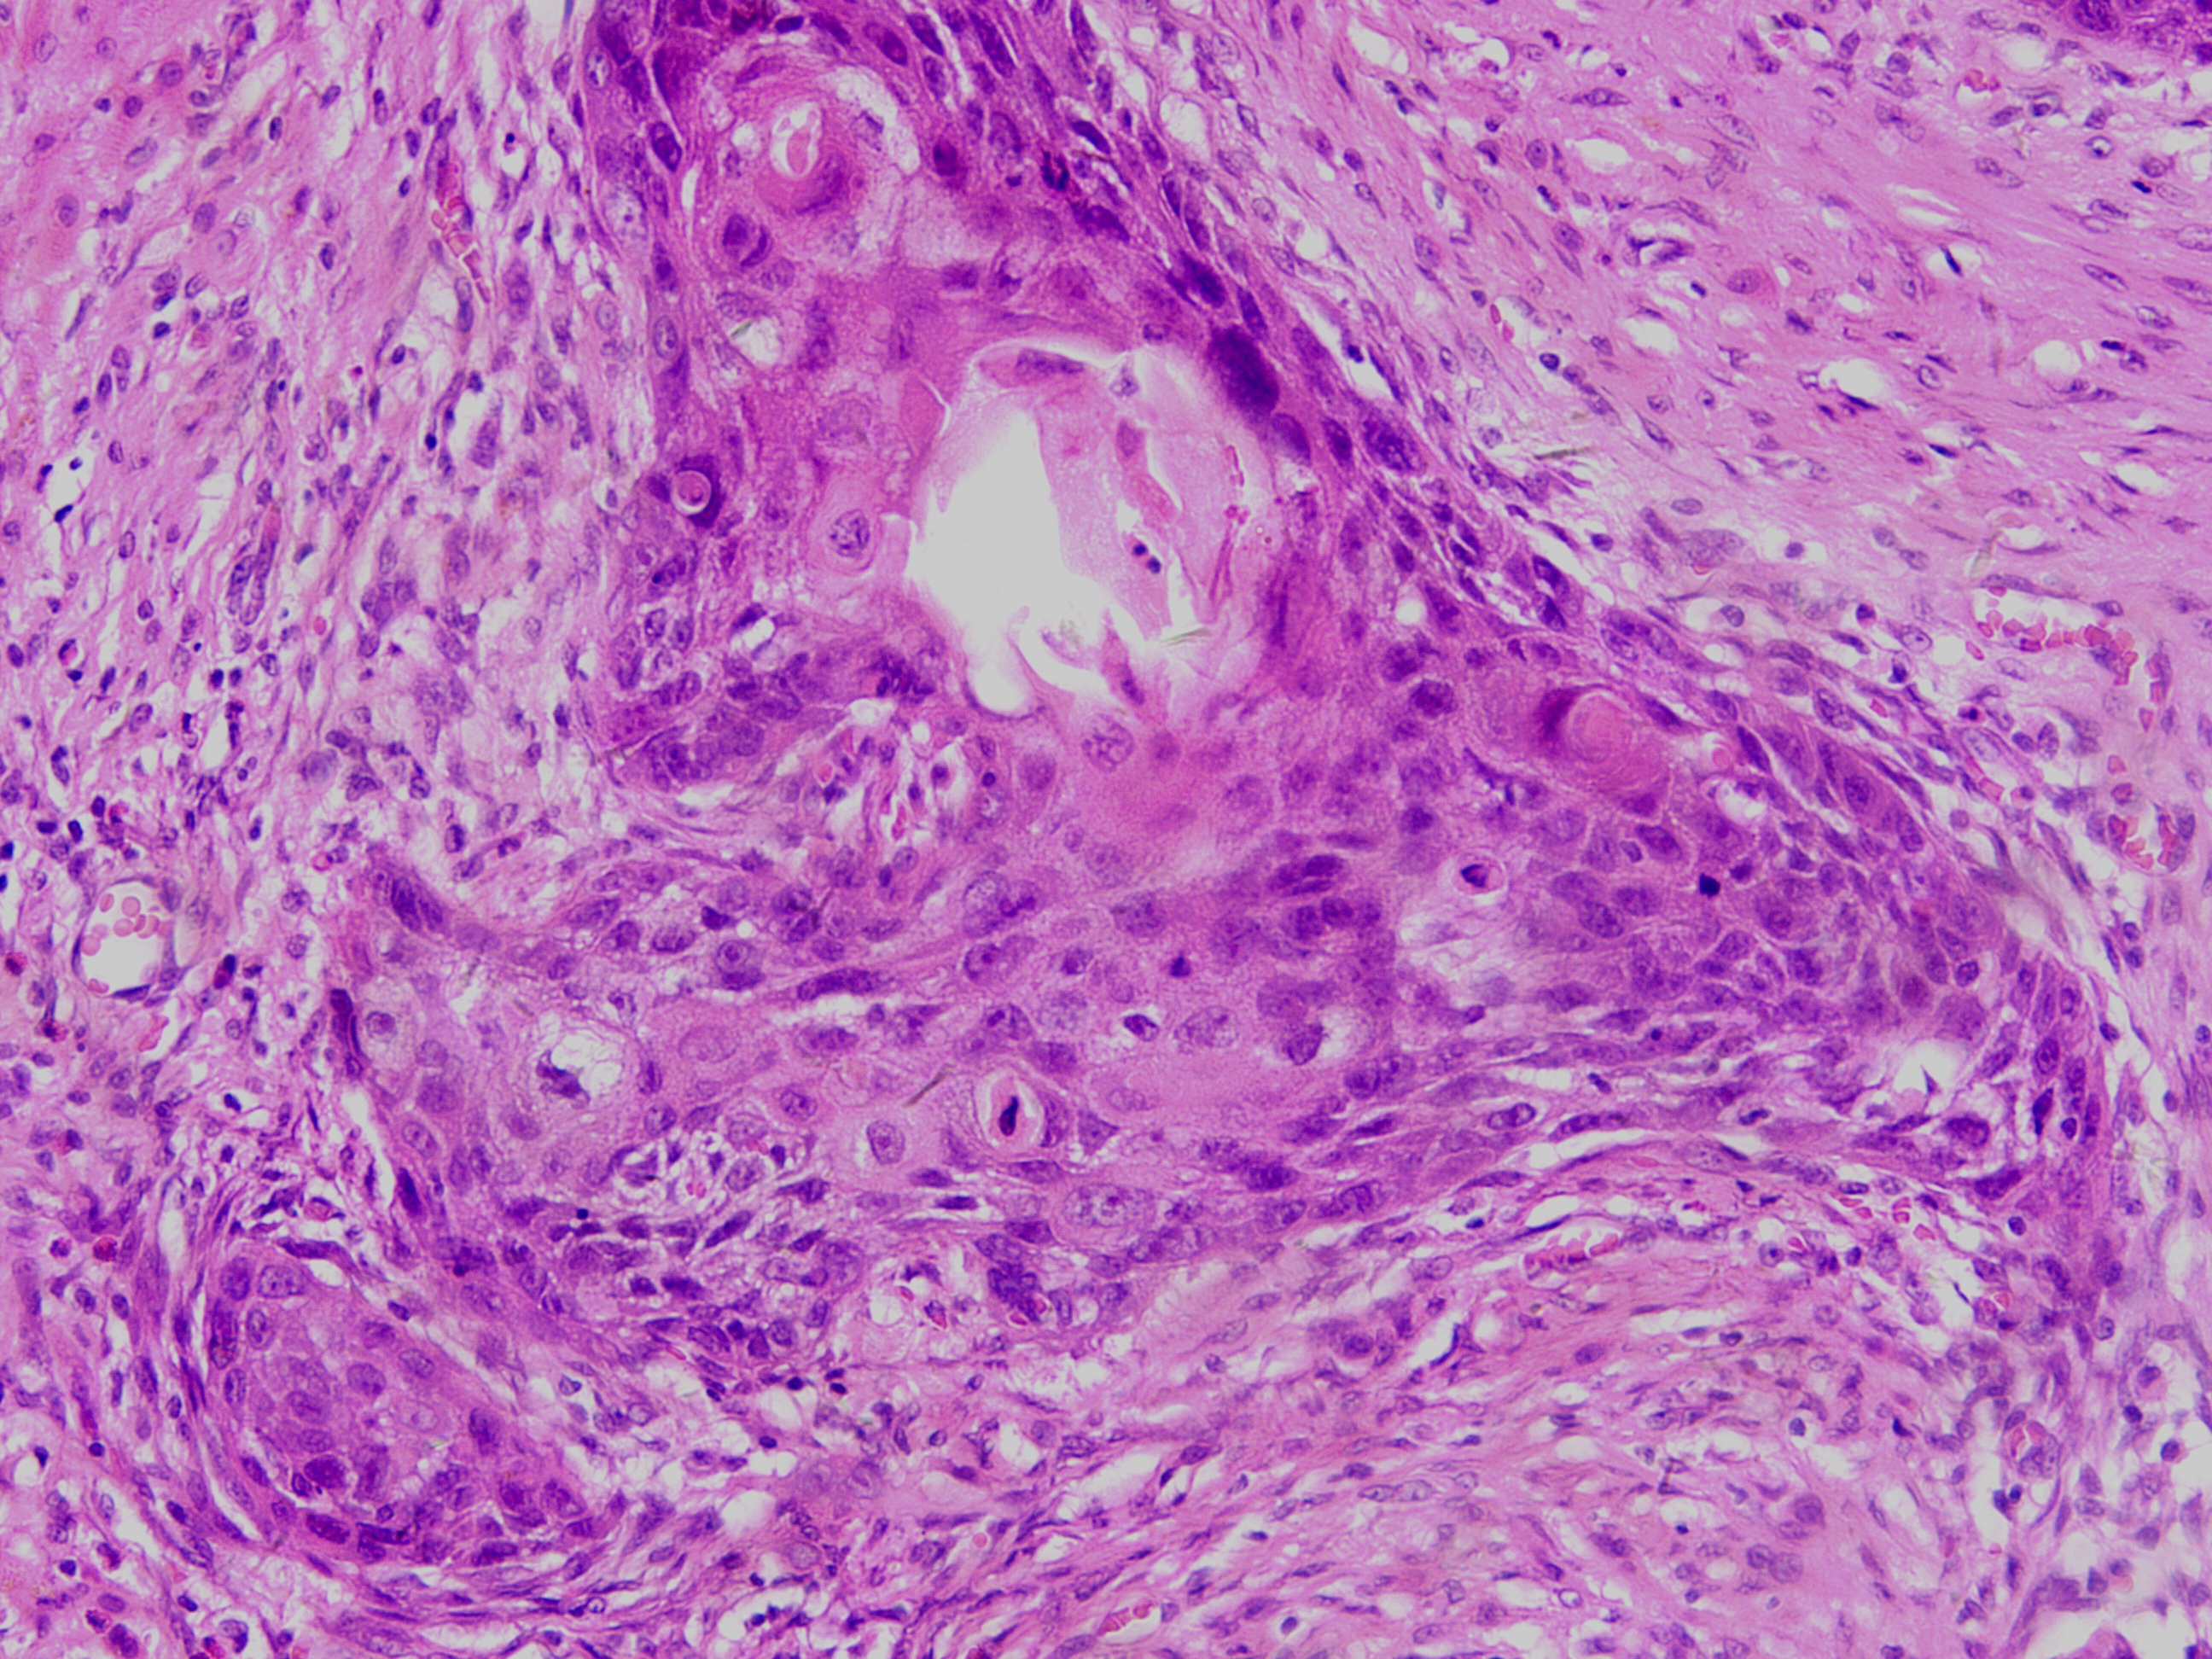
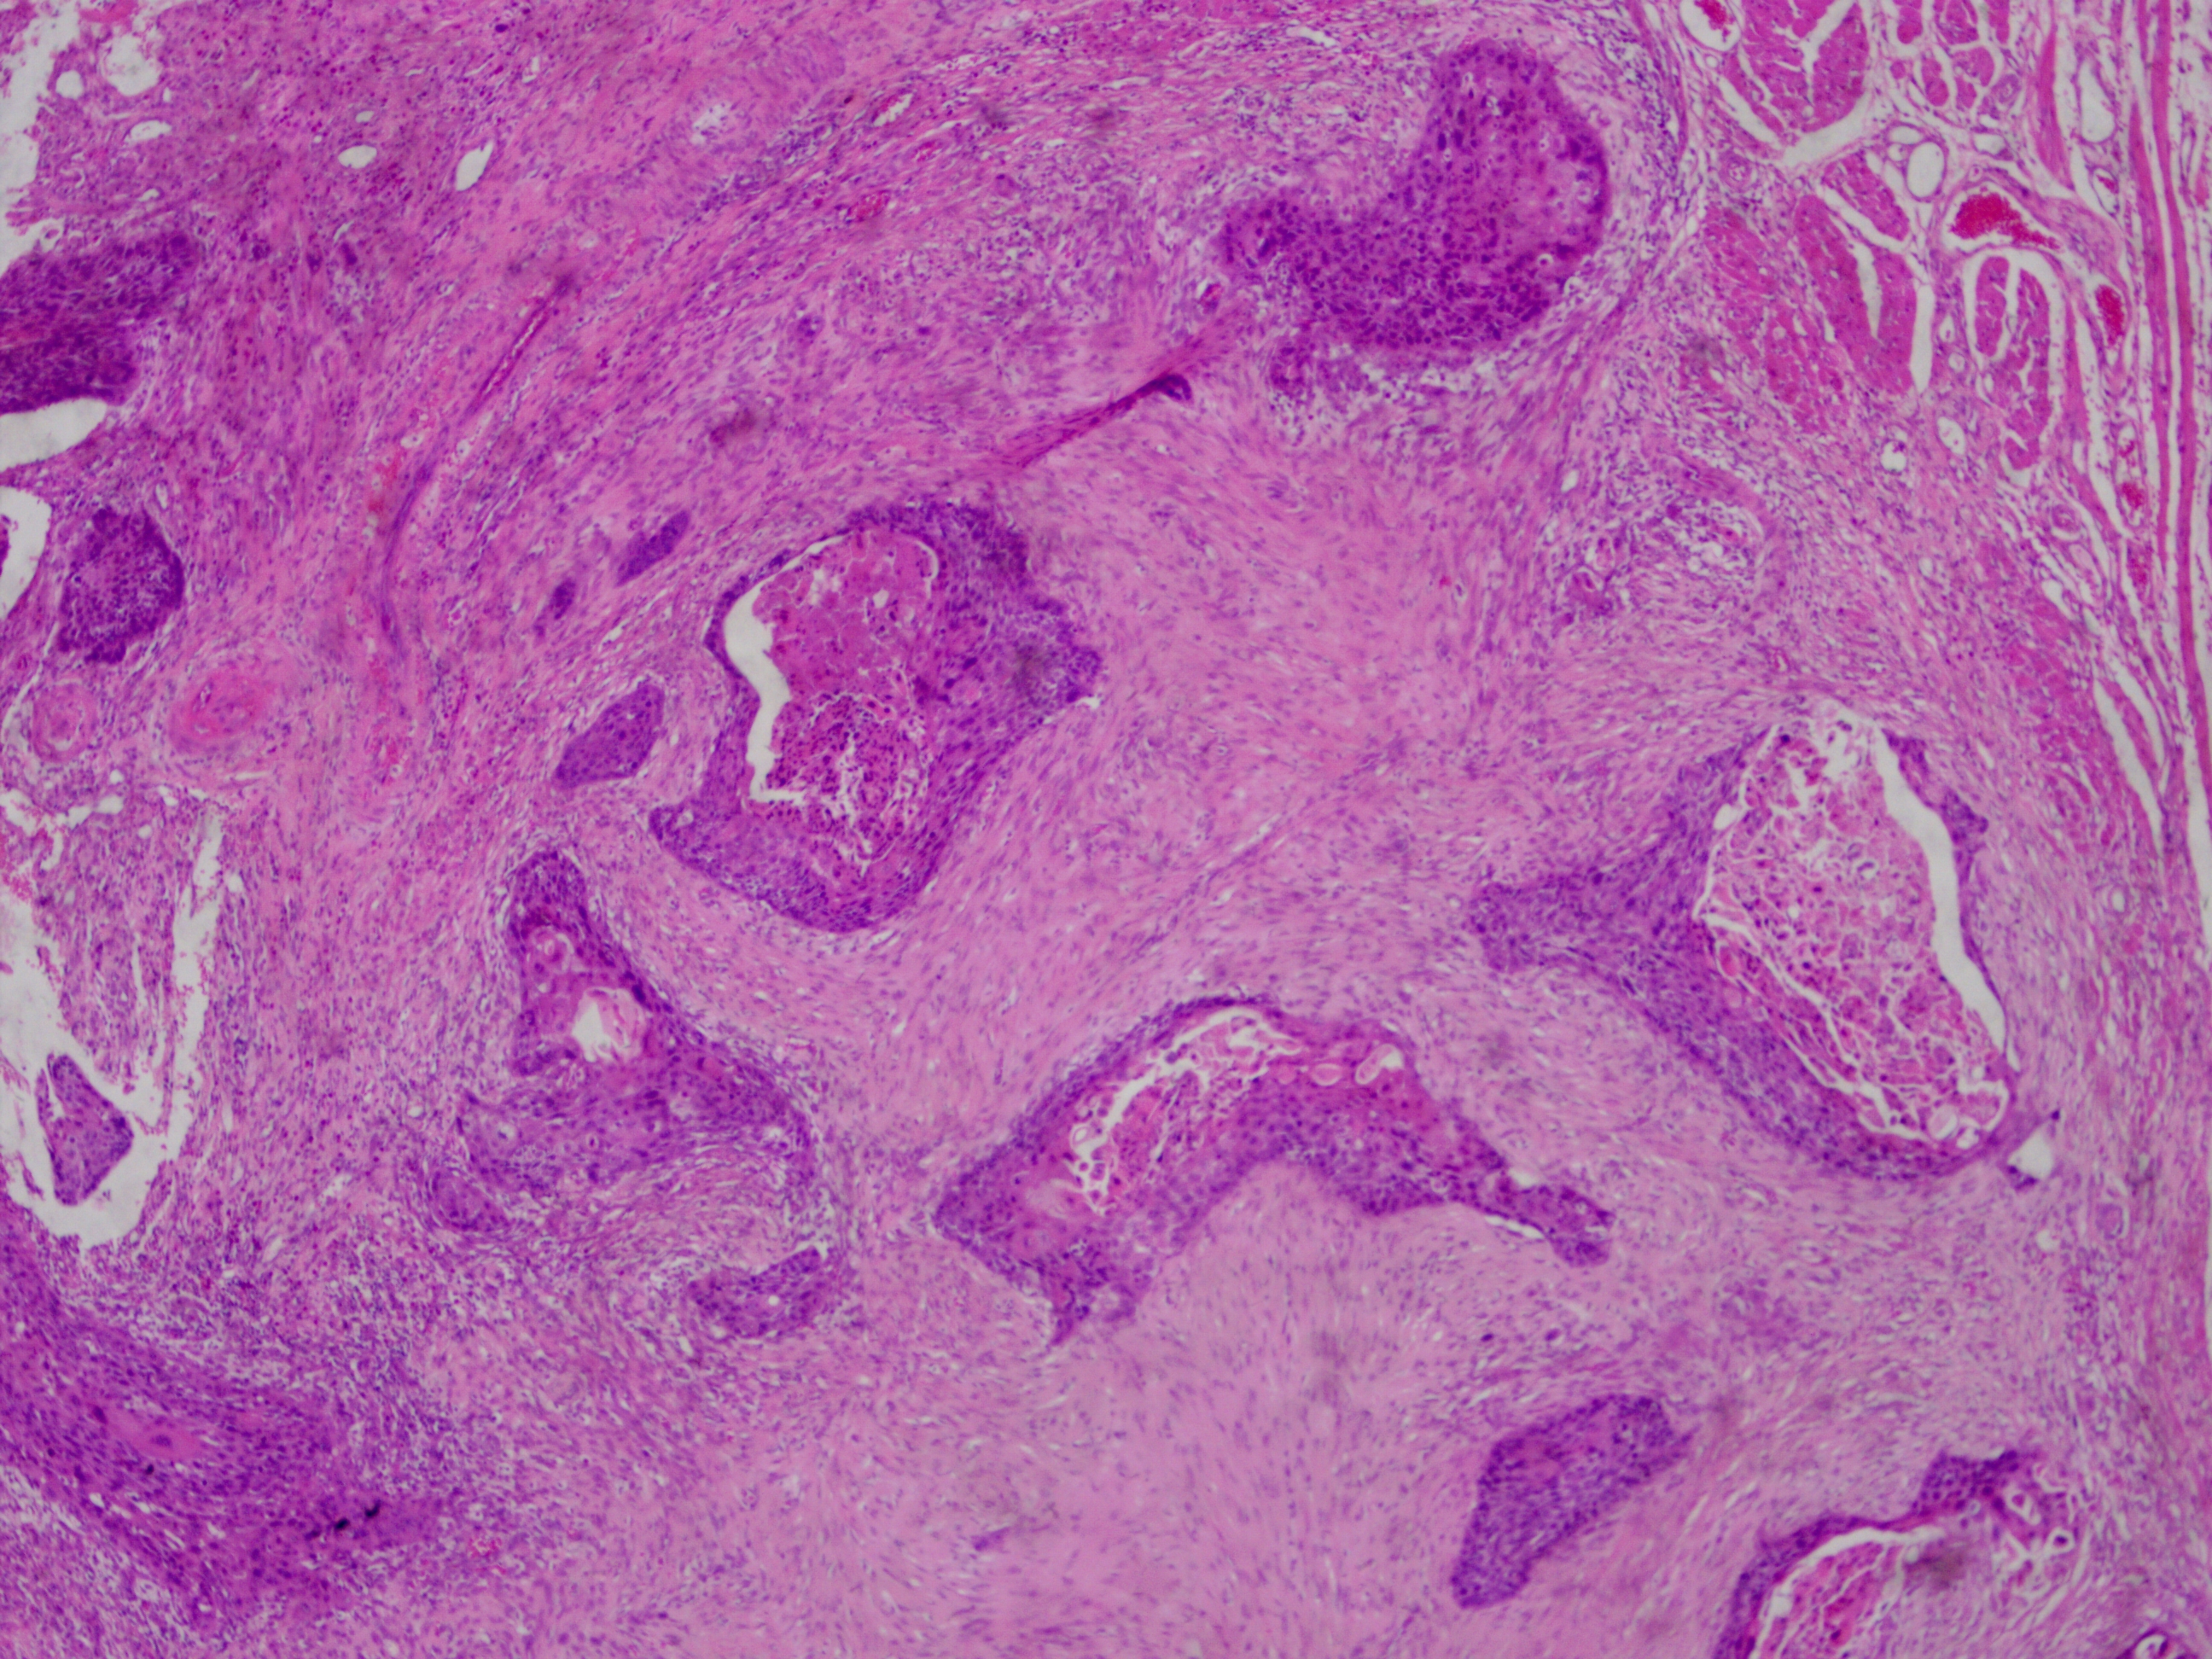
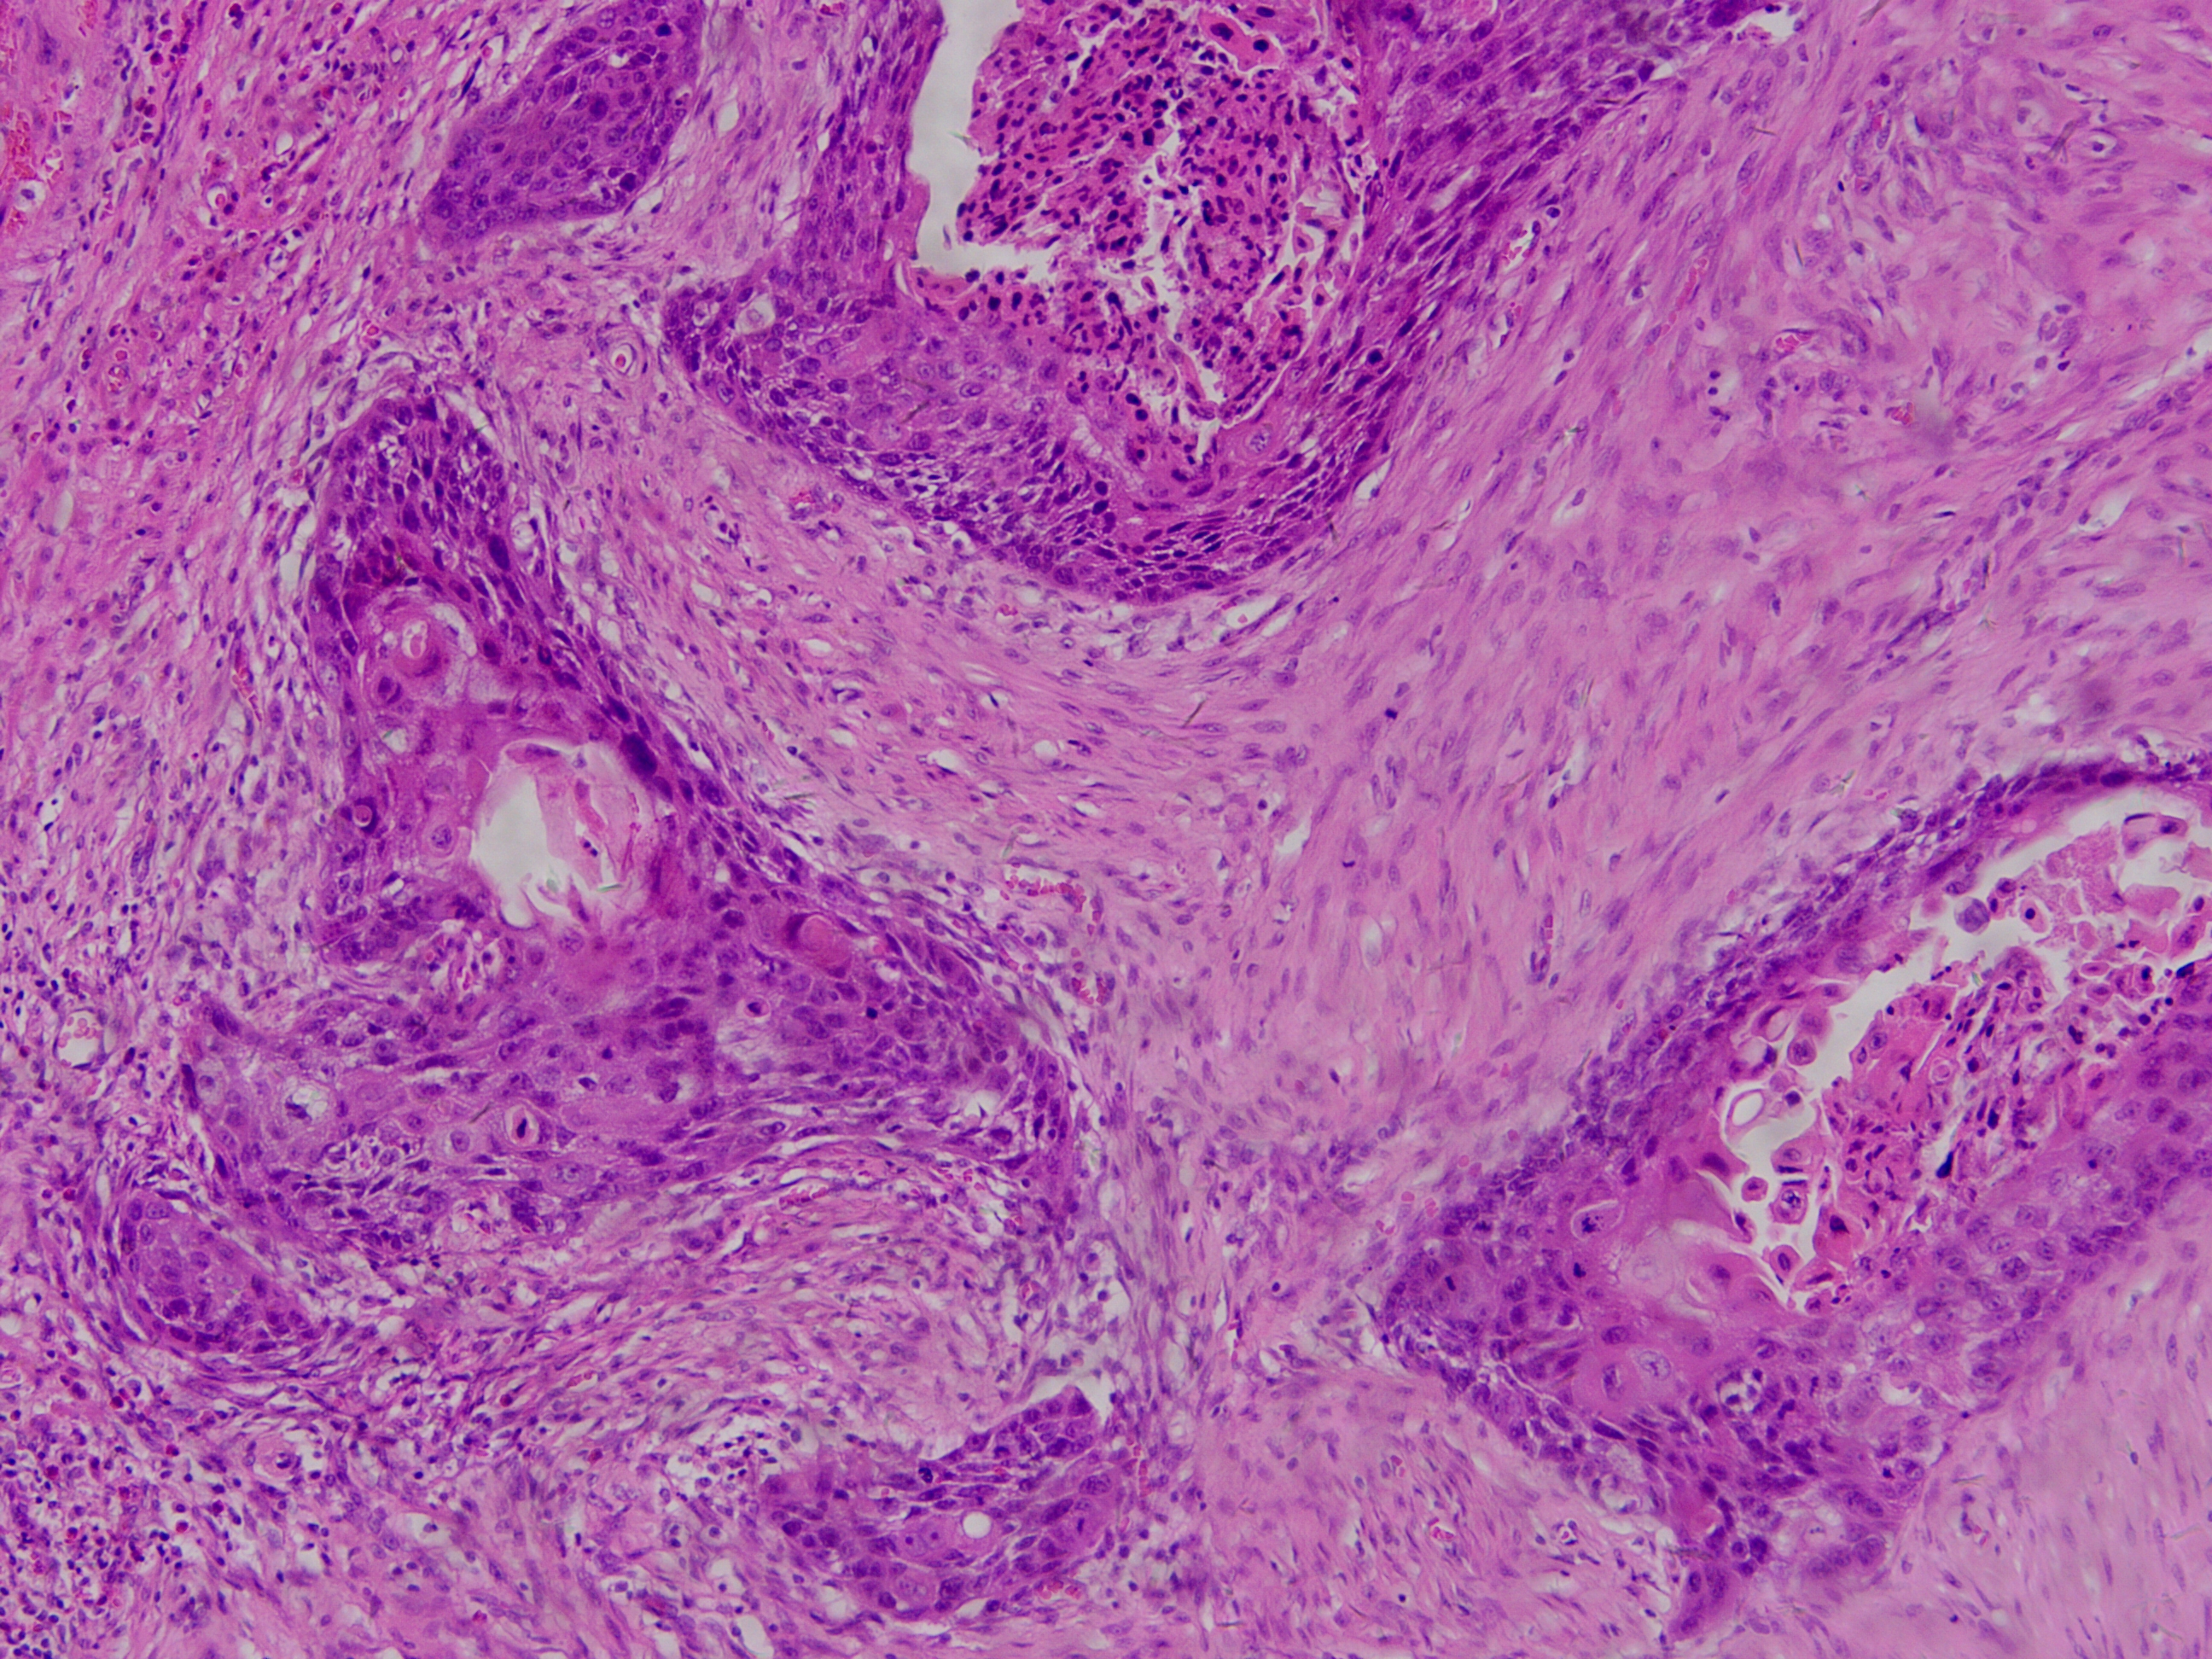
H&E section from the tongue showing the central part of the tumor at ×200, ×40 and ×100, in that order.
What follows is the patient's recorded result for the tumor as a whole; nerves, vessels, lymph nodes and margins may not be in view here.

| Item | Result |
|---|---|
| Diagnosis | oral squamous cell carcinoma |
| Histologic grade | moderately differentiated |
| Perineural invasion (PNI) | not recorded |
| Intravascular tumor emboli | not recorded |
| Regional lymph node metastasis | not recorded |
| Resection margin | clear of tumor |